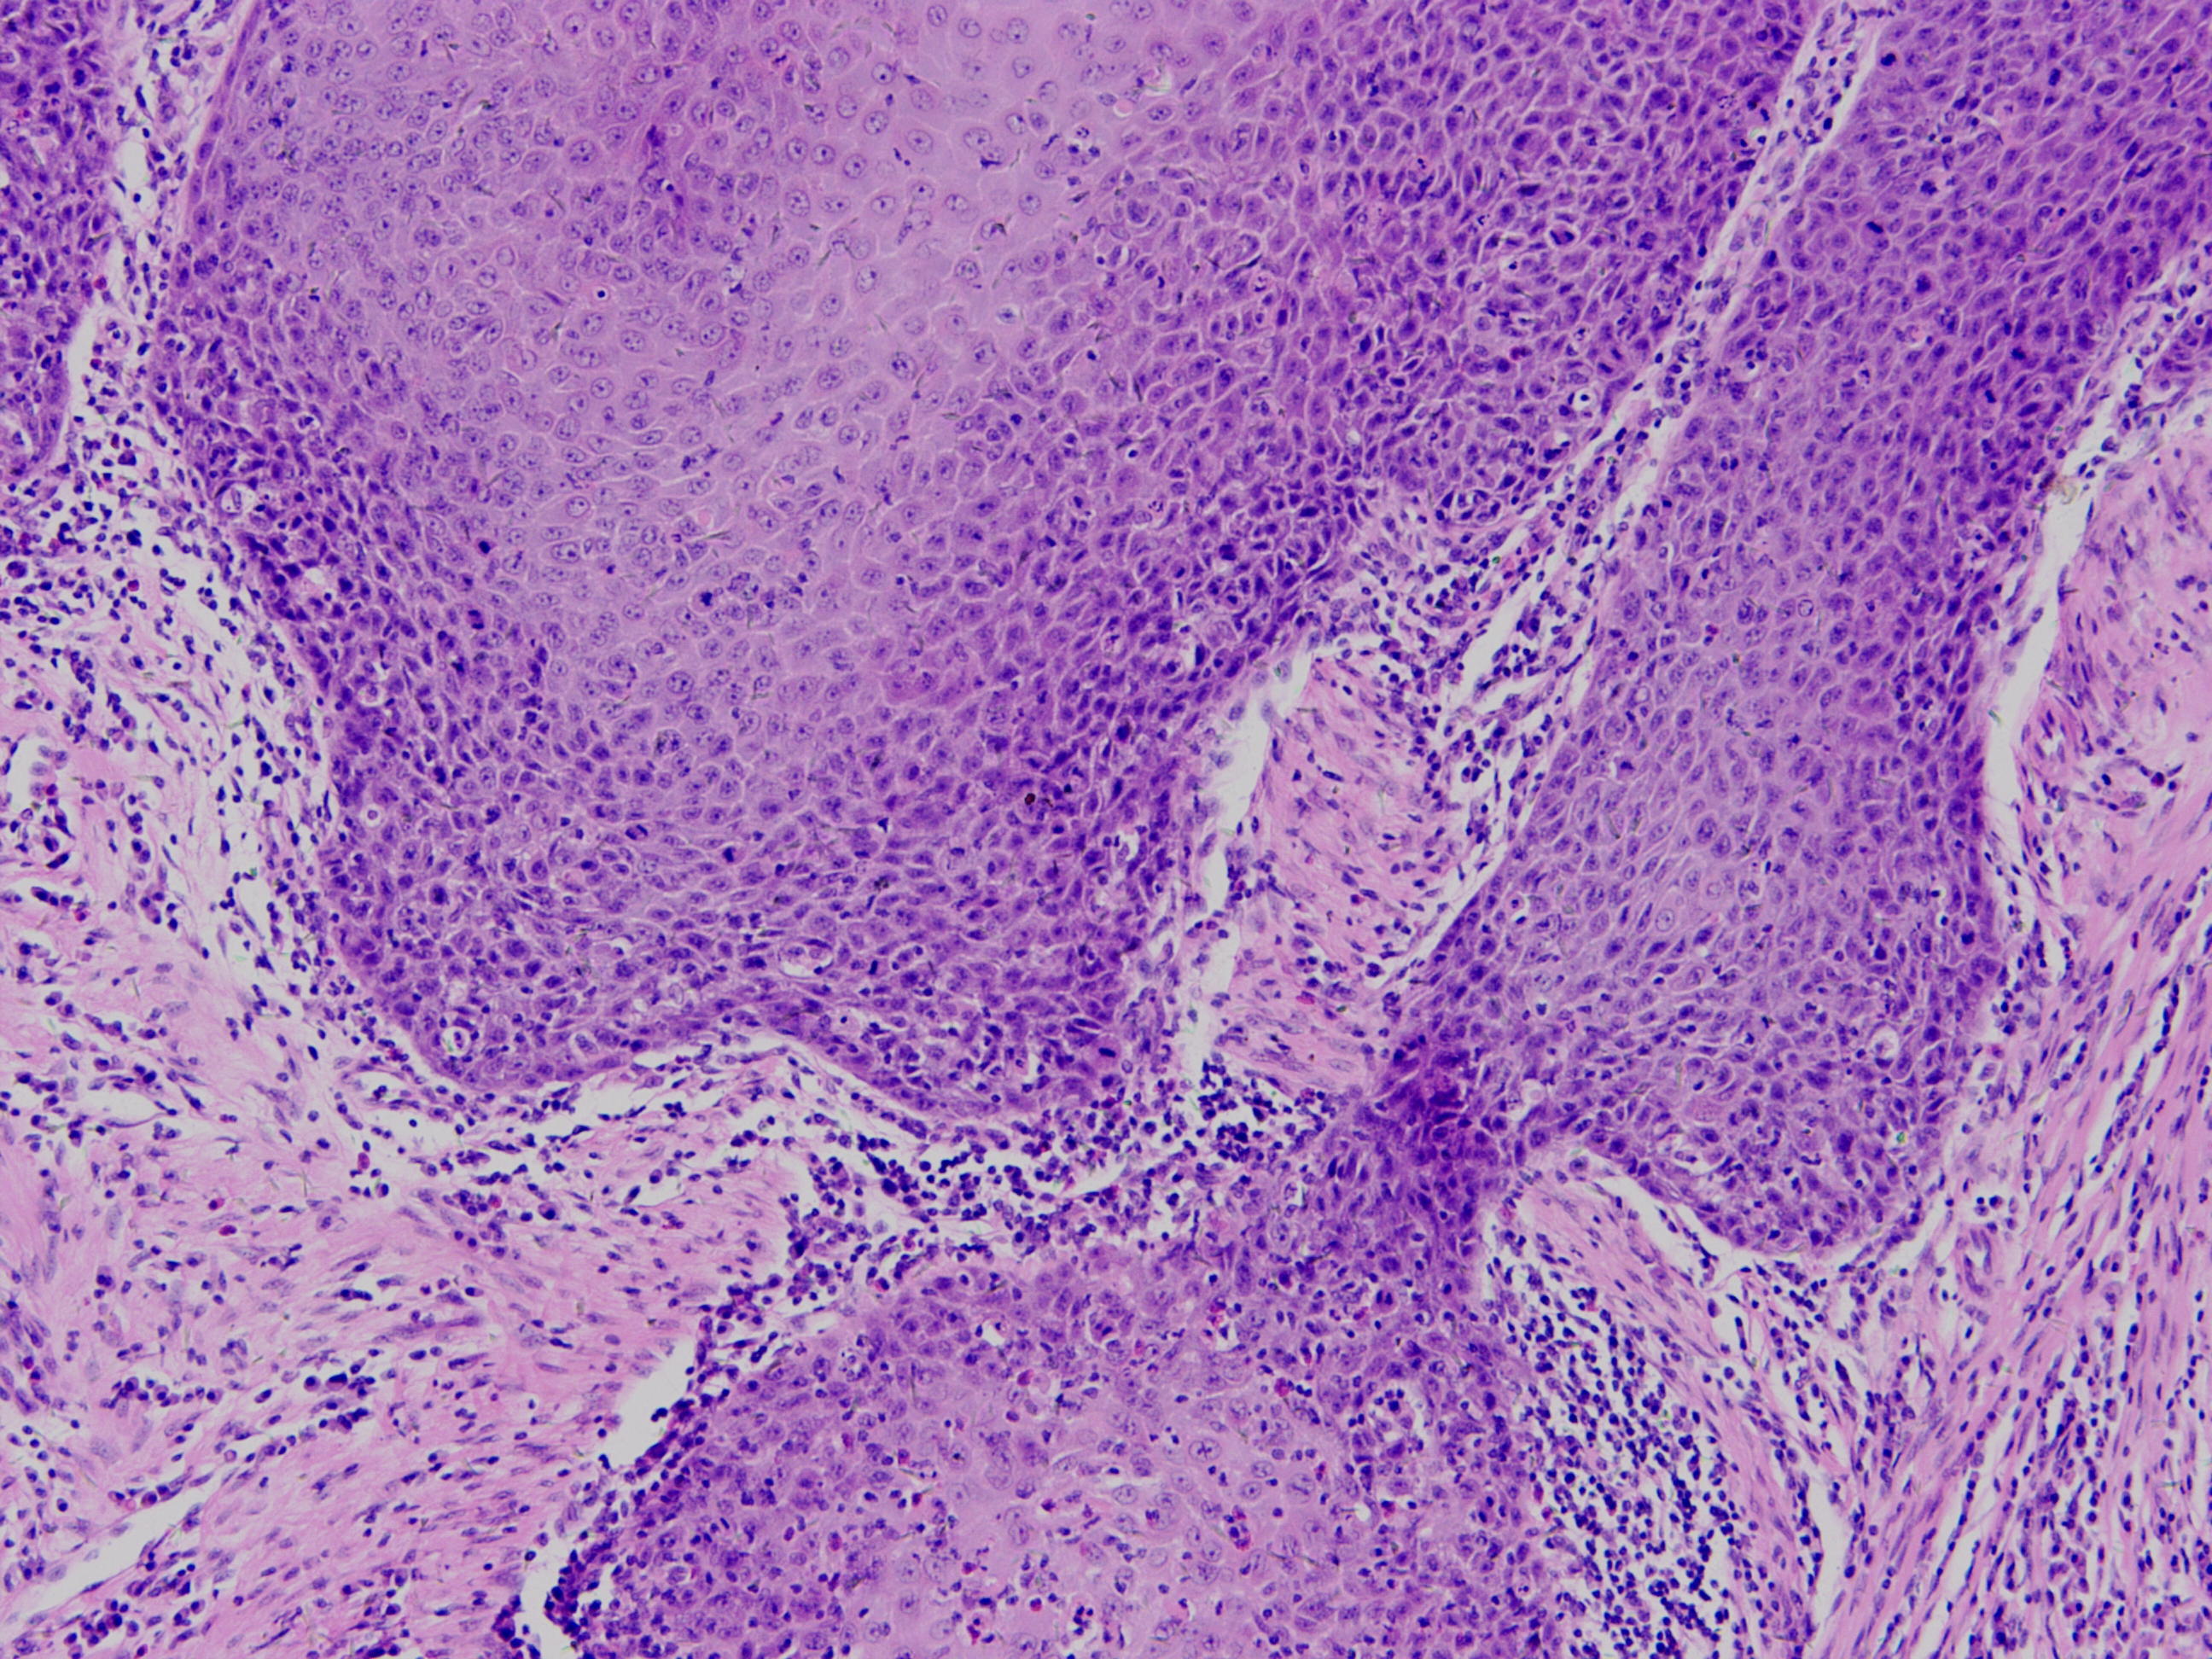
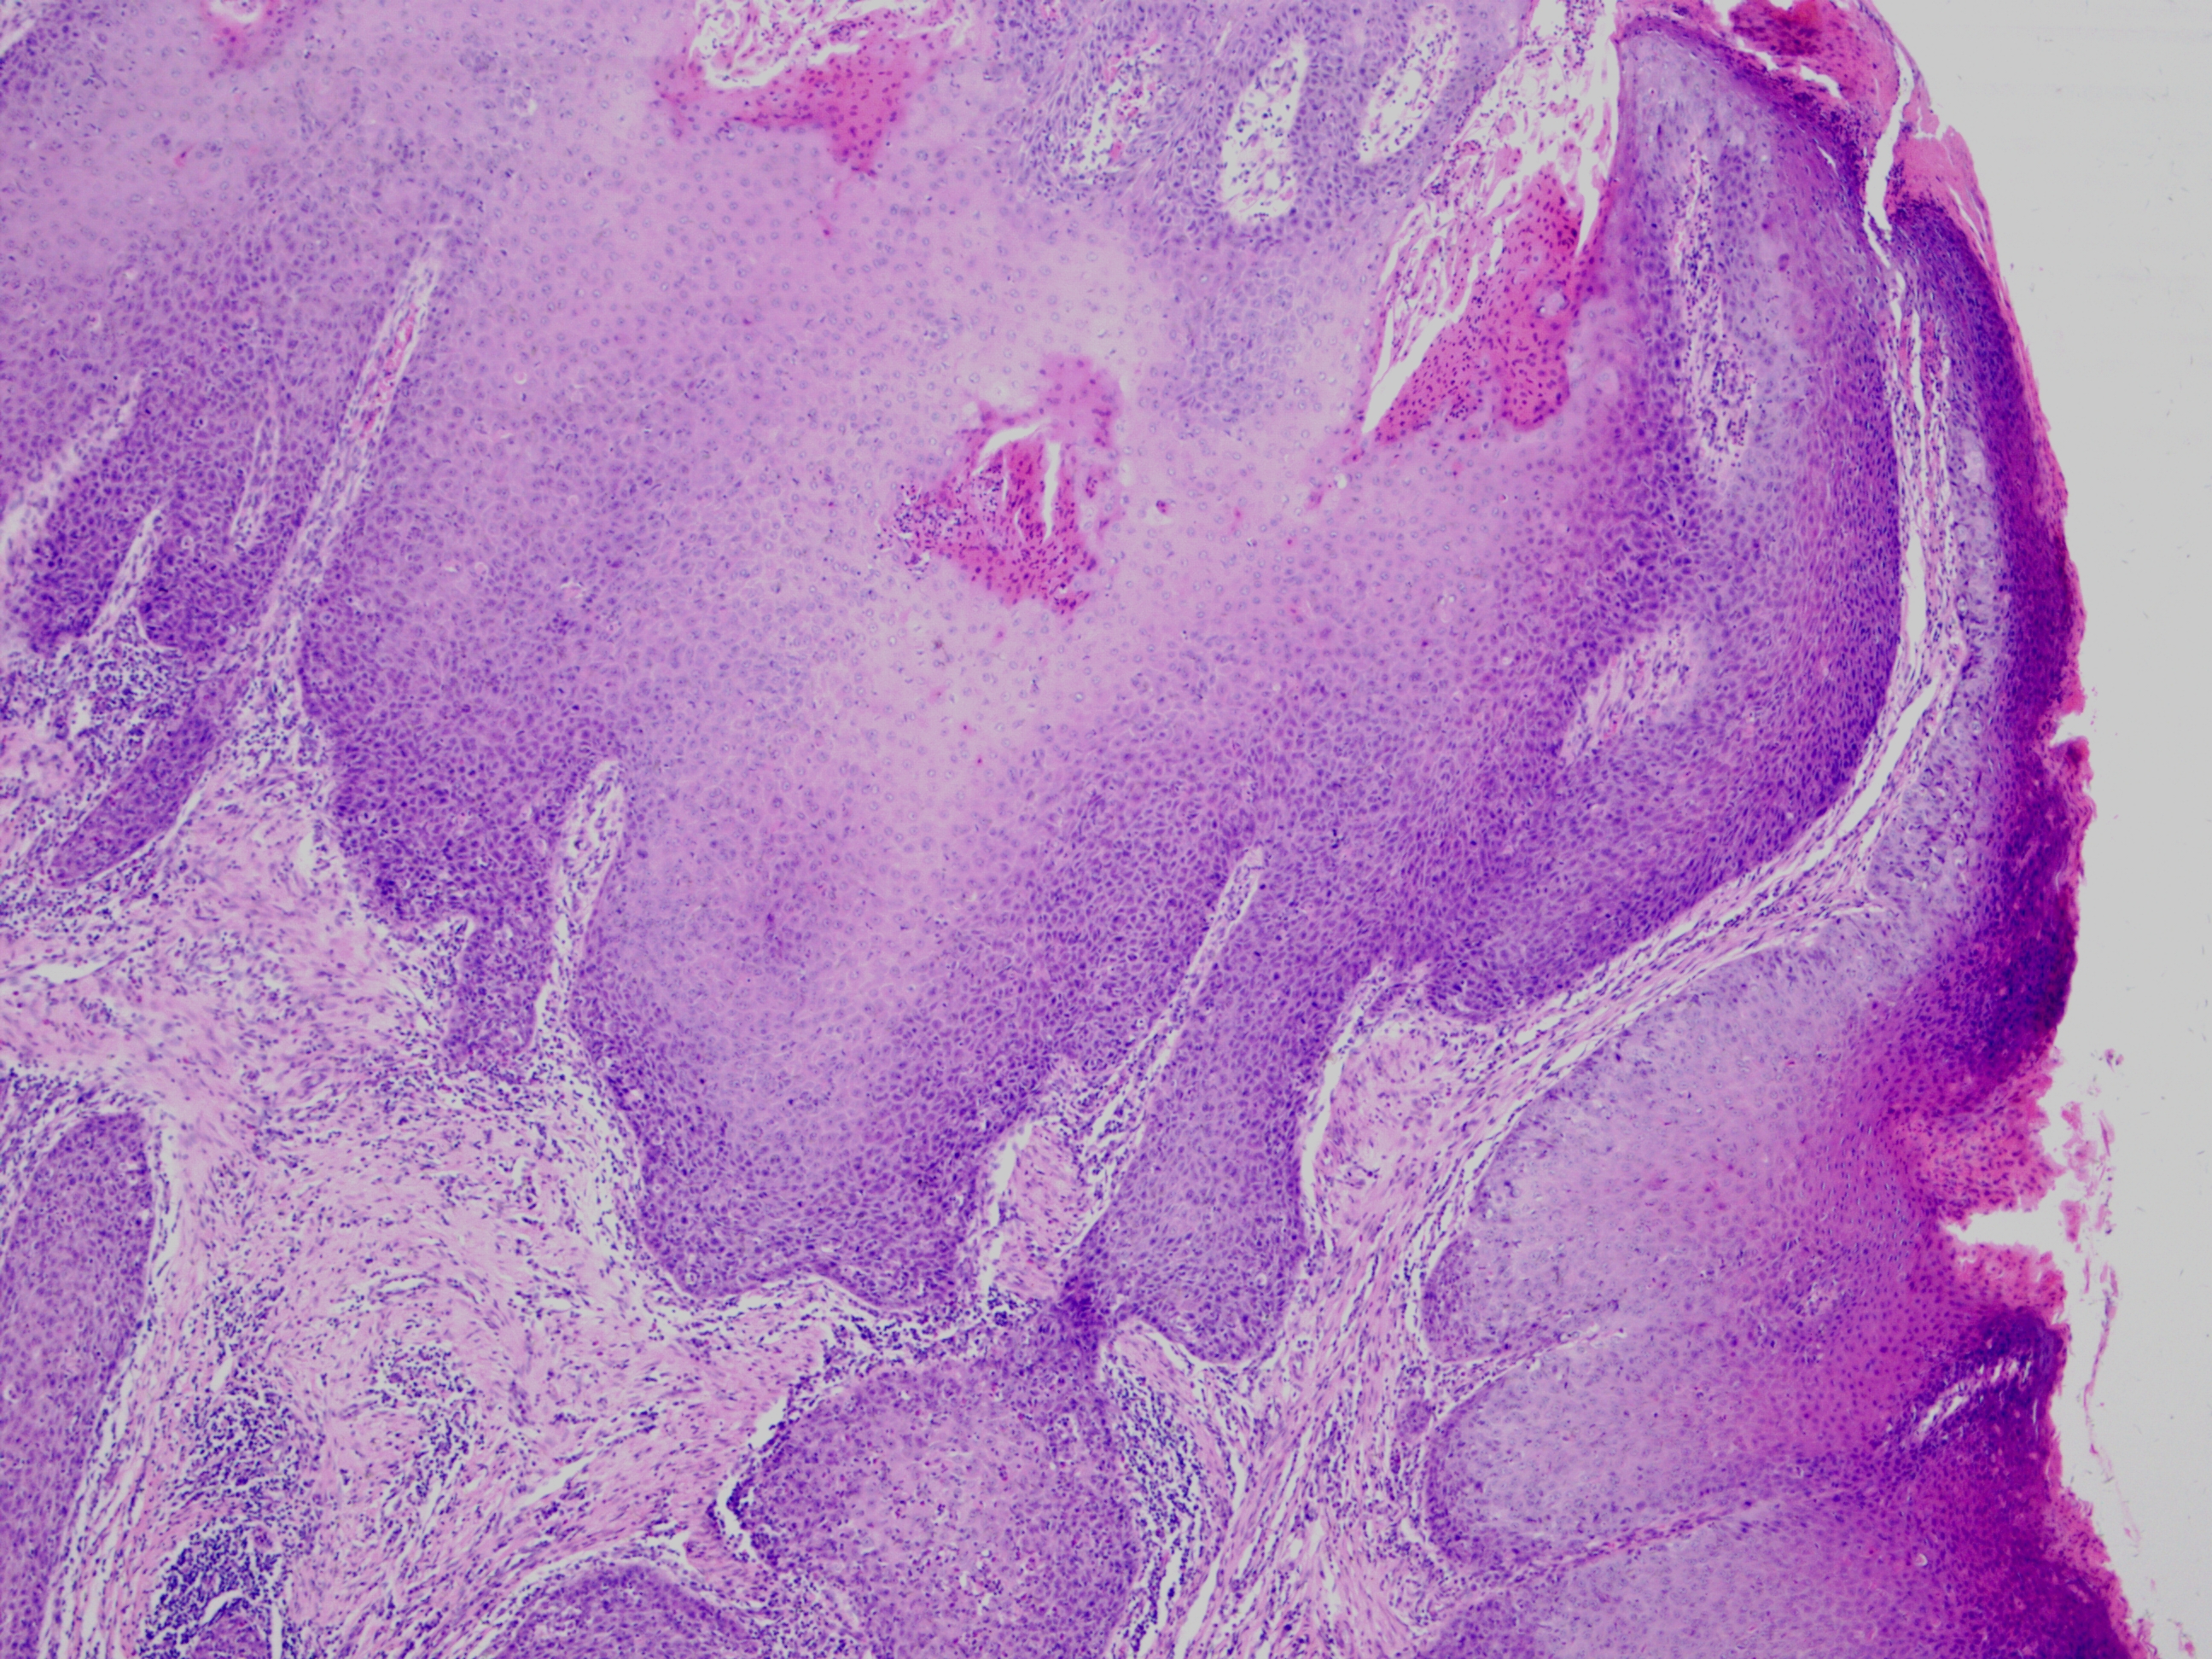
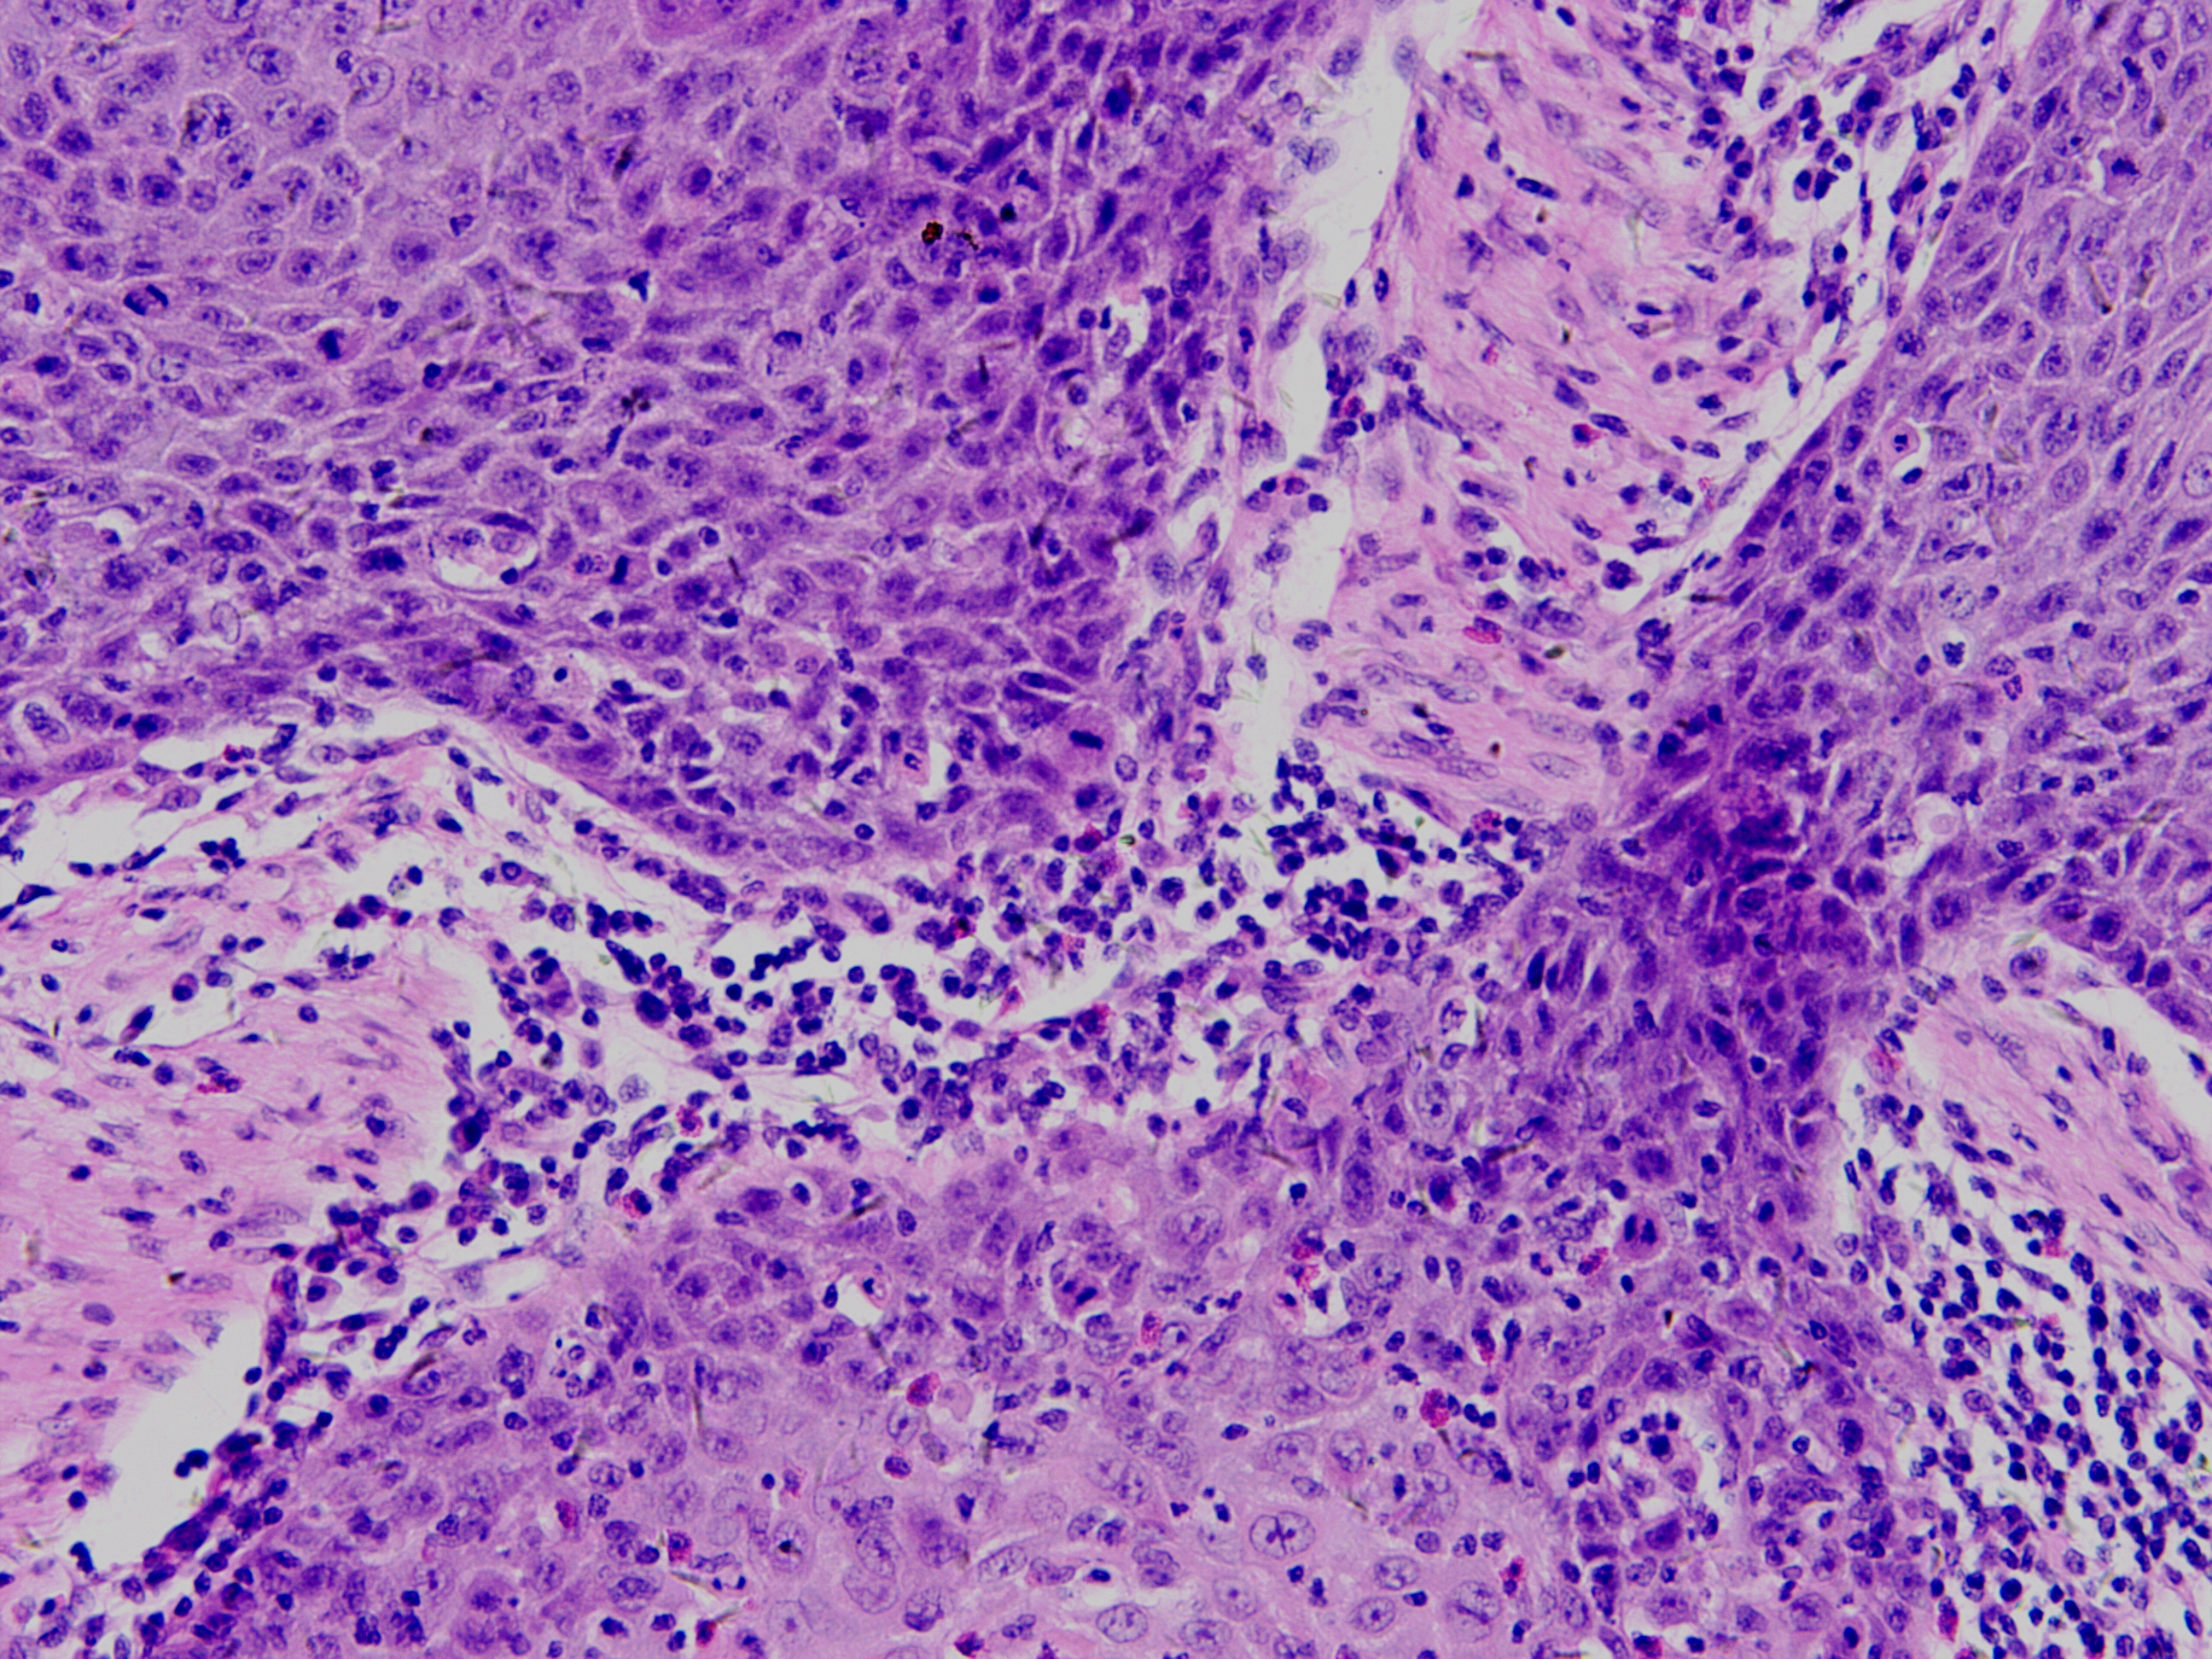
Formalin-fixed, paraffin-embedded tissue from the tongue, stained with H&E; three microscope photos from the lesion at total magnifications of 100×, 40× and 200×, in that order.
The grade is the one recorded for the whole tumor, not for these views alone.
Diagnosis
Moderately differentiated squamous cell carcinoma (G2).